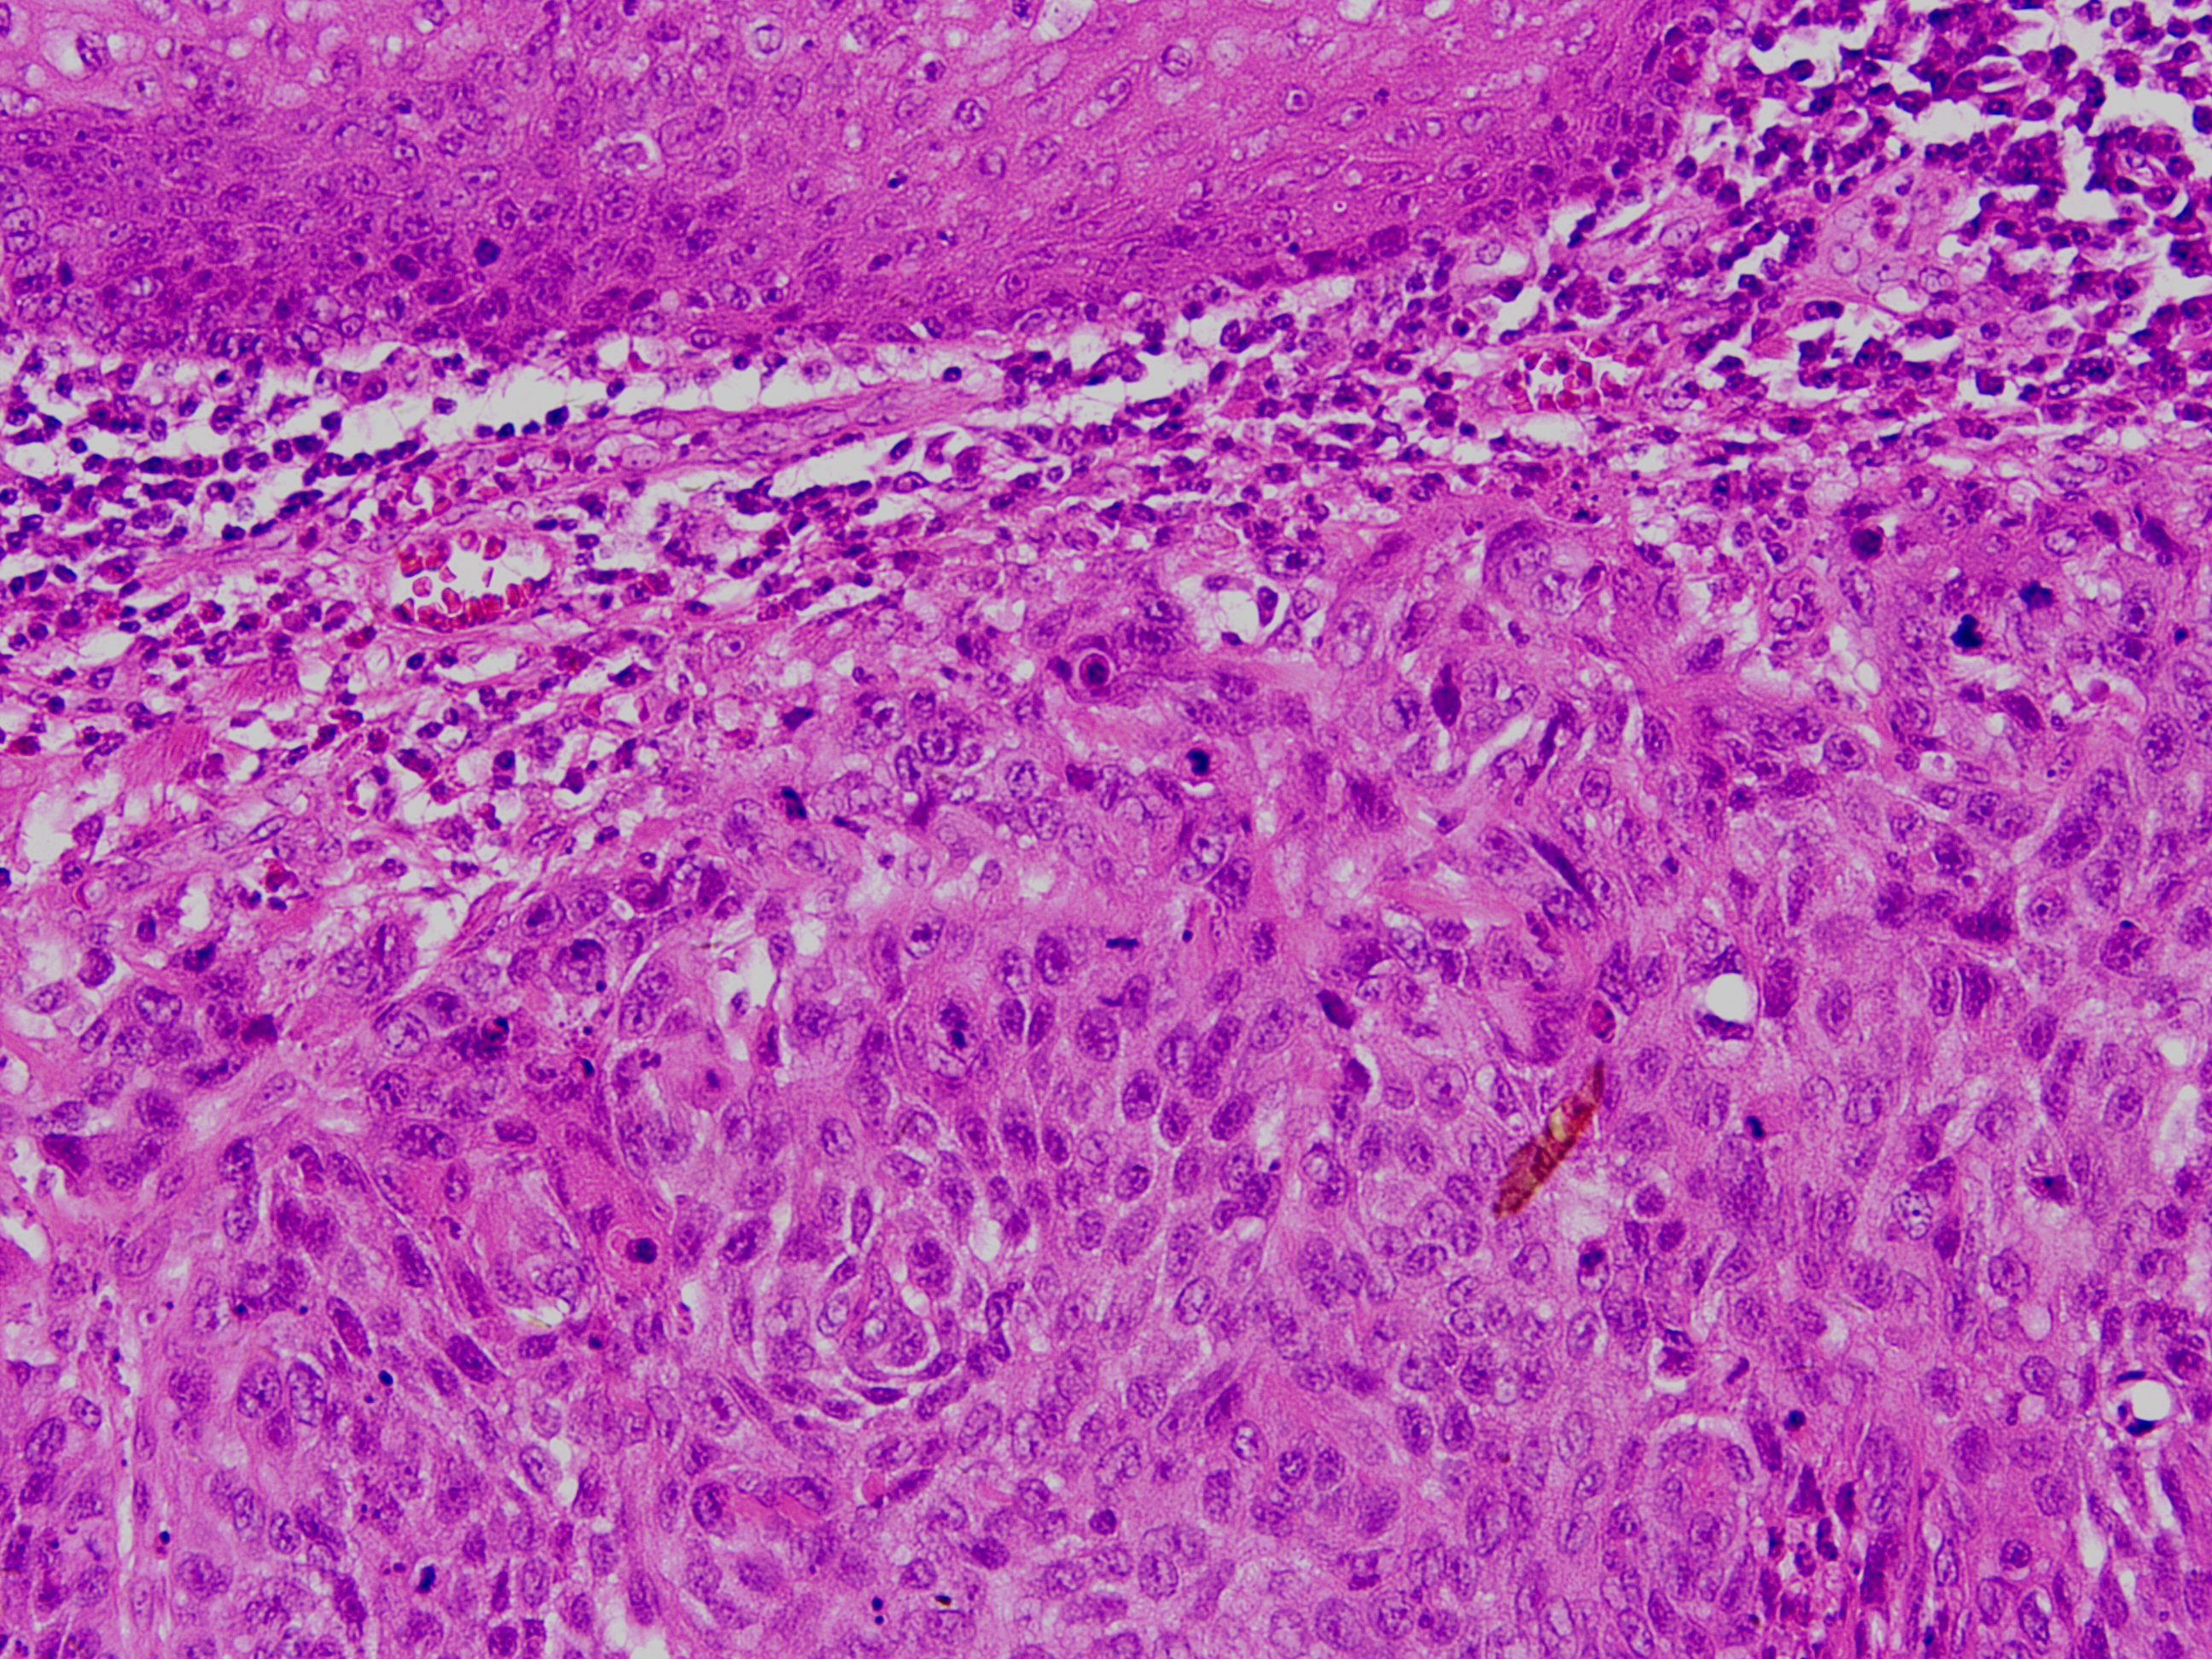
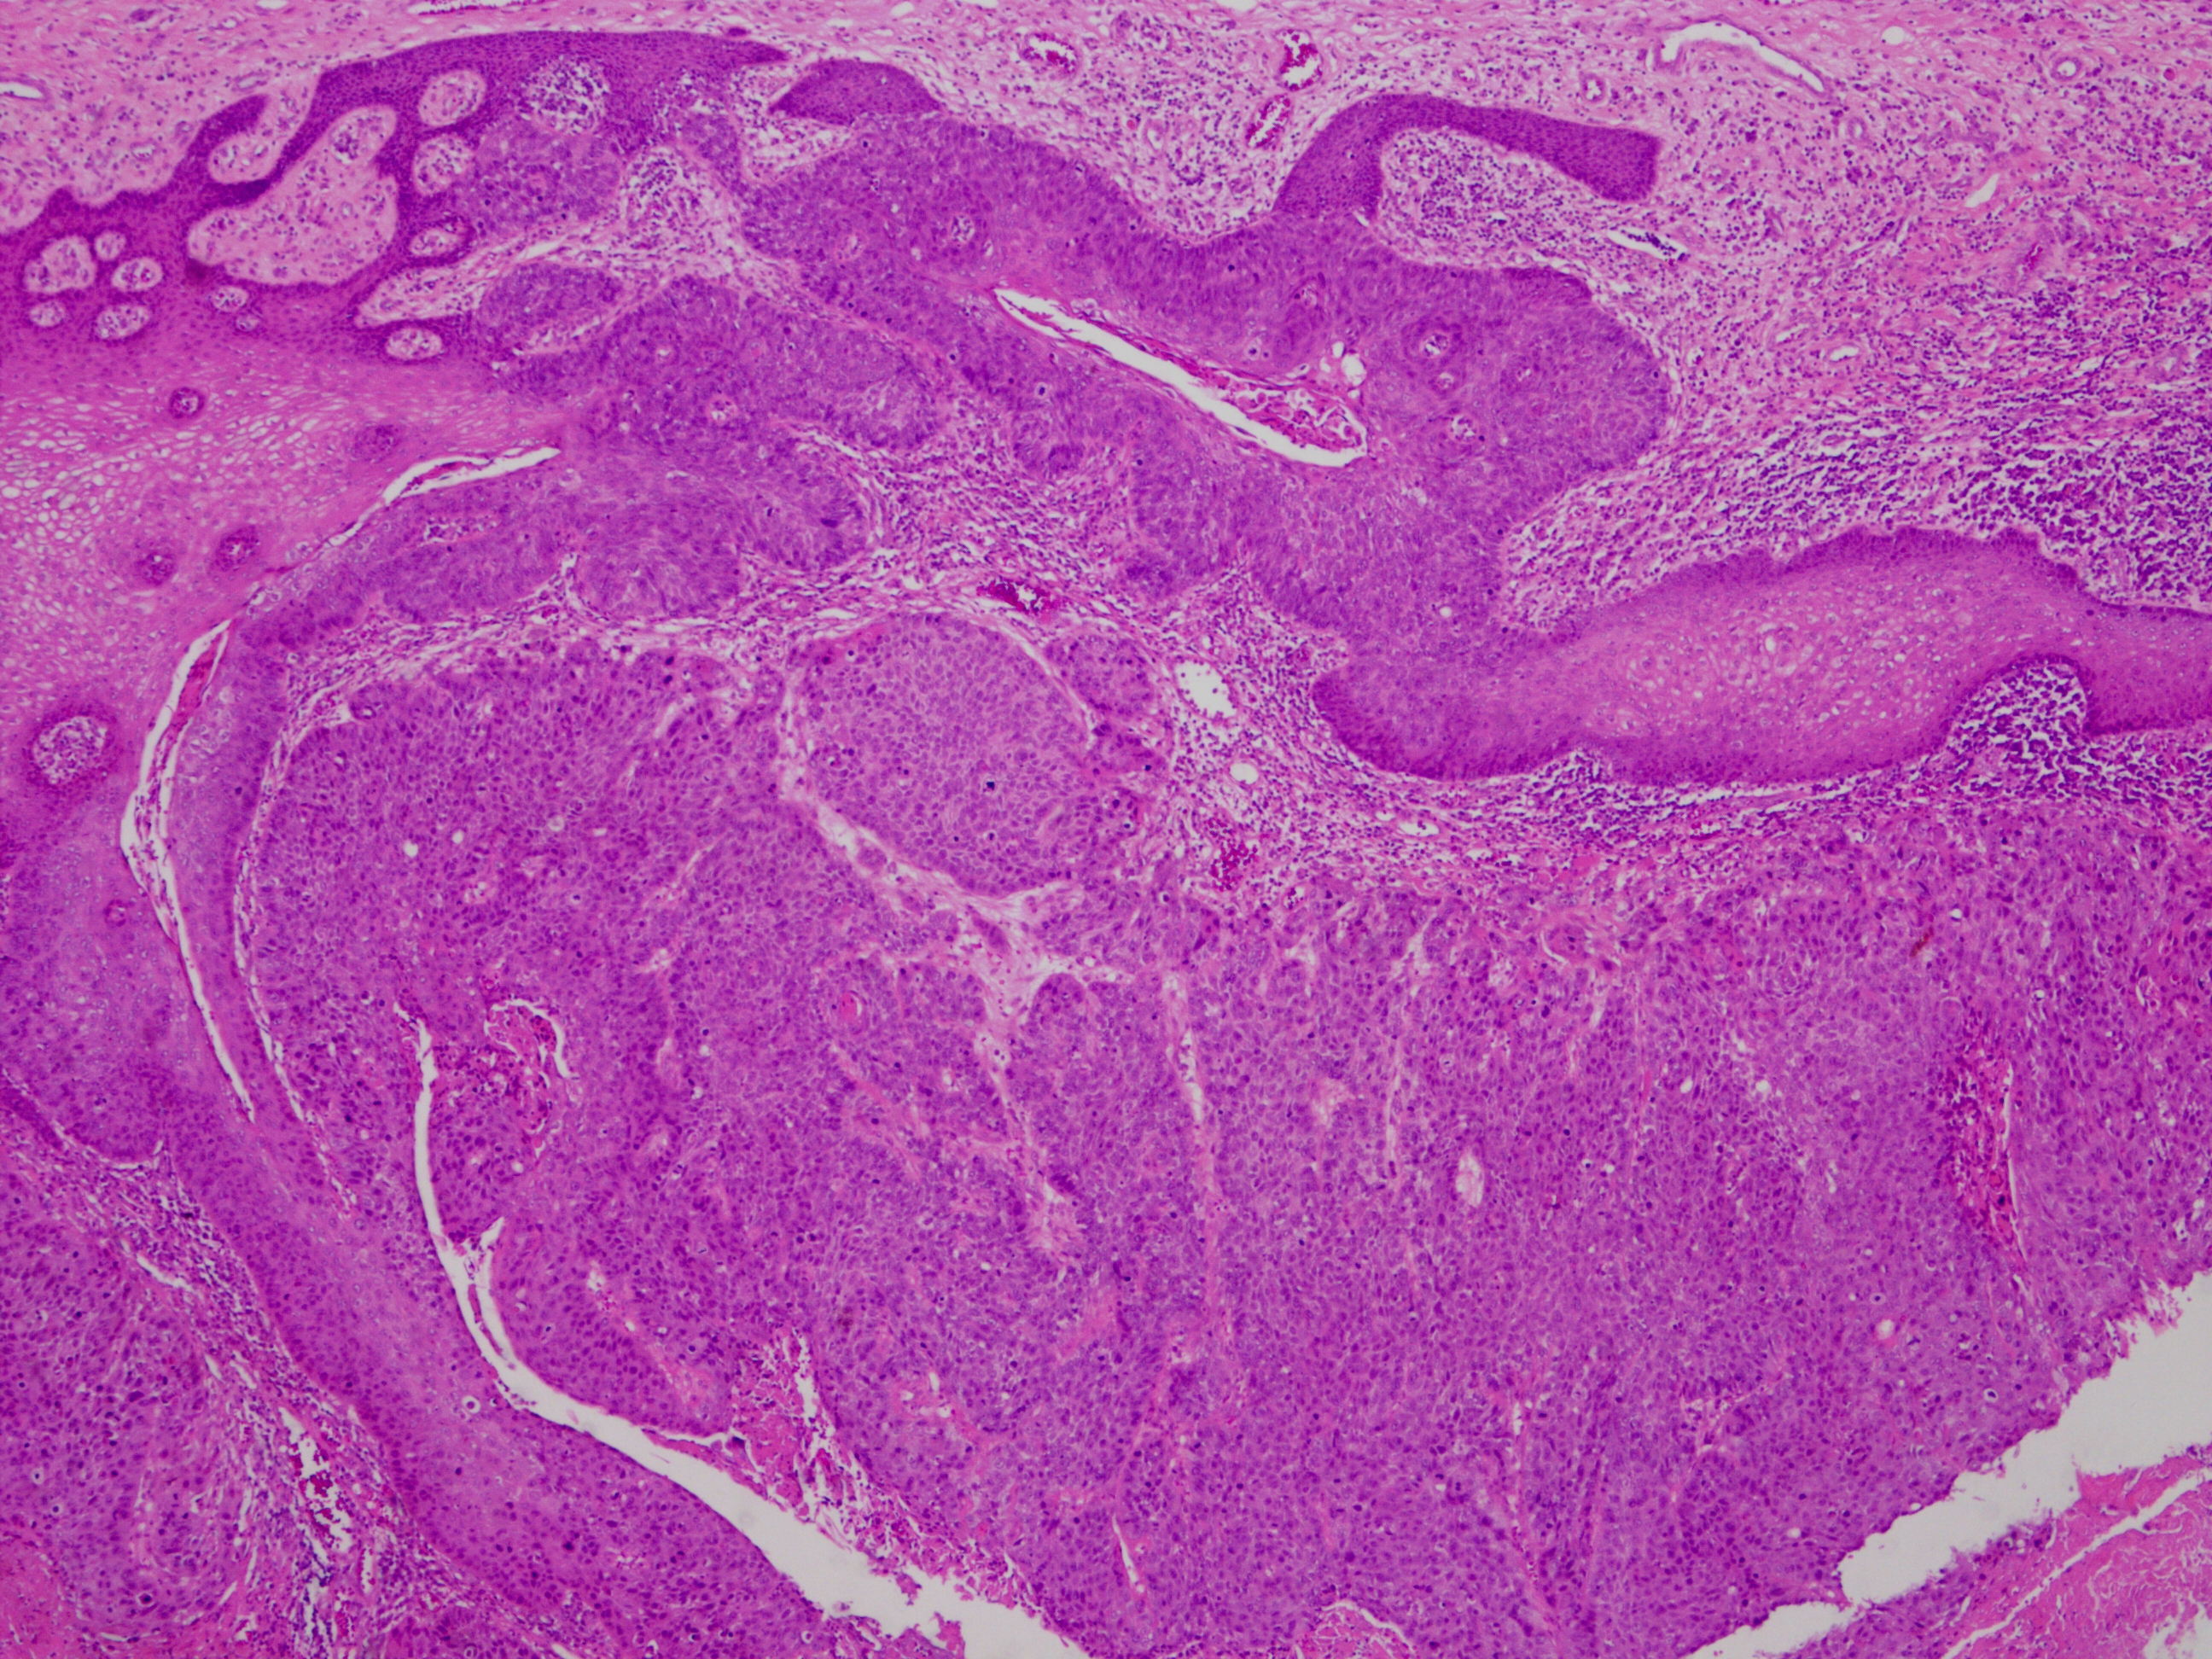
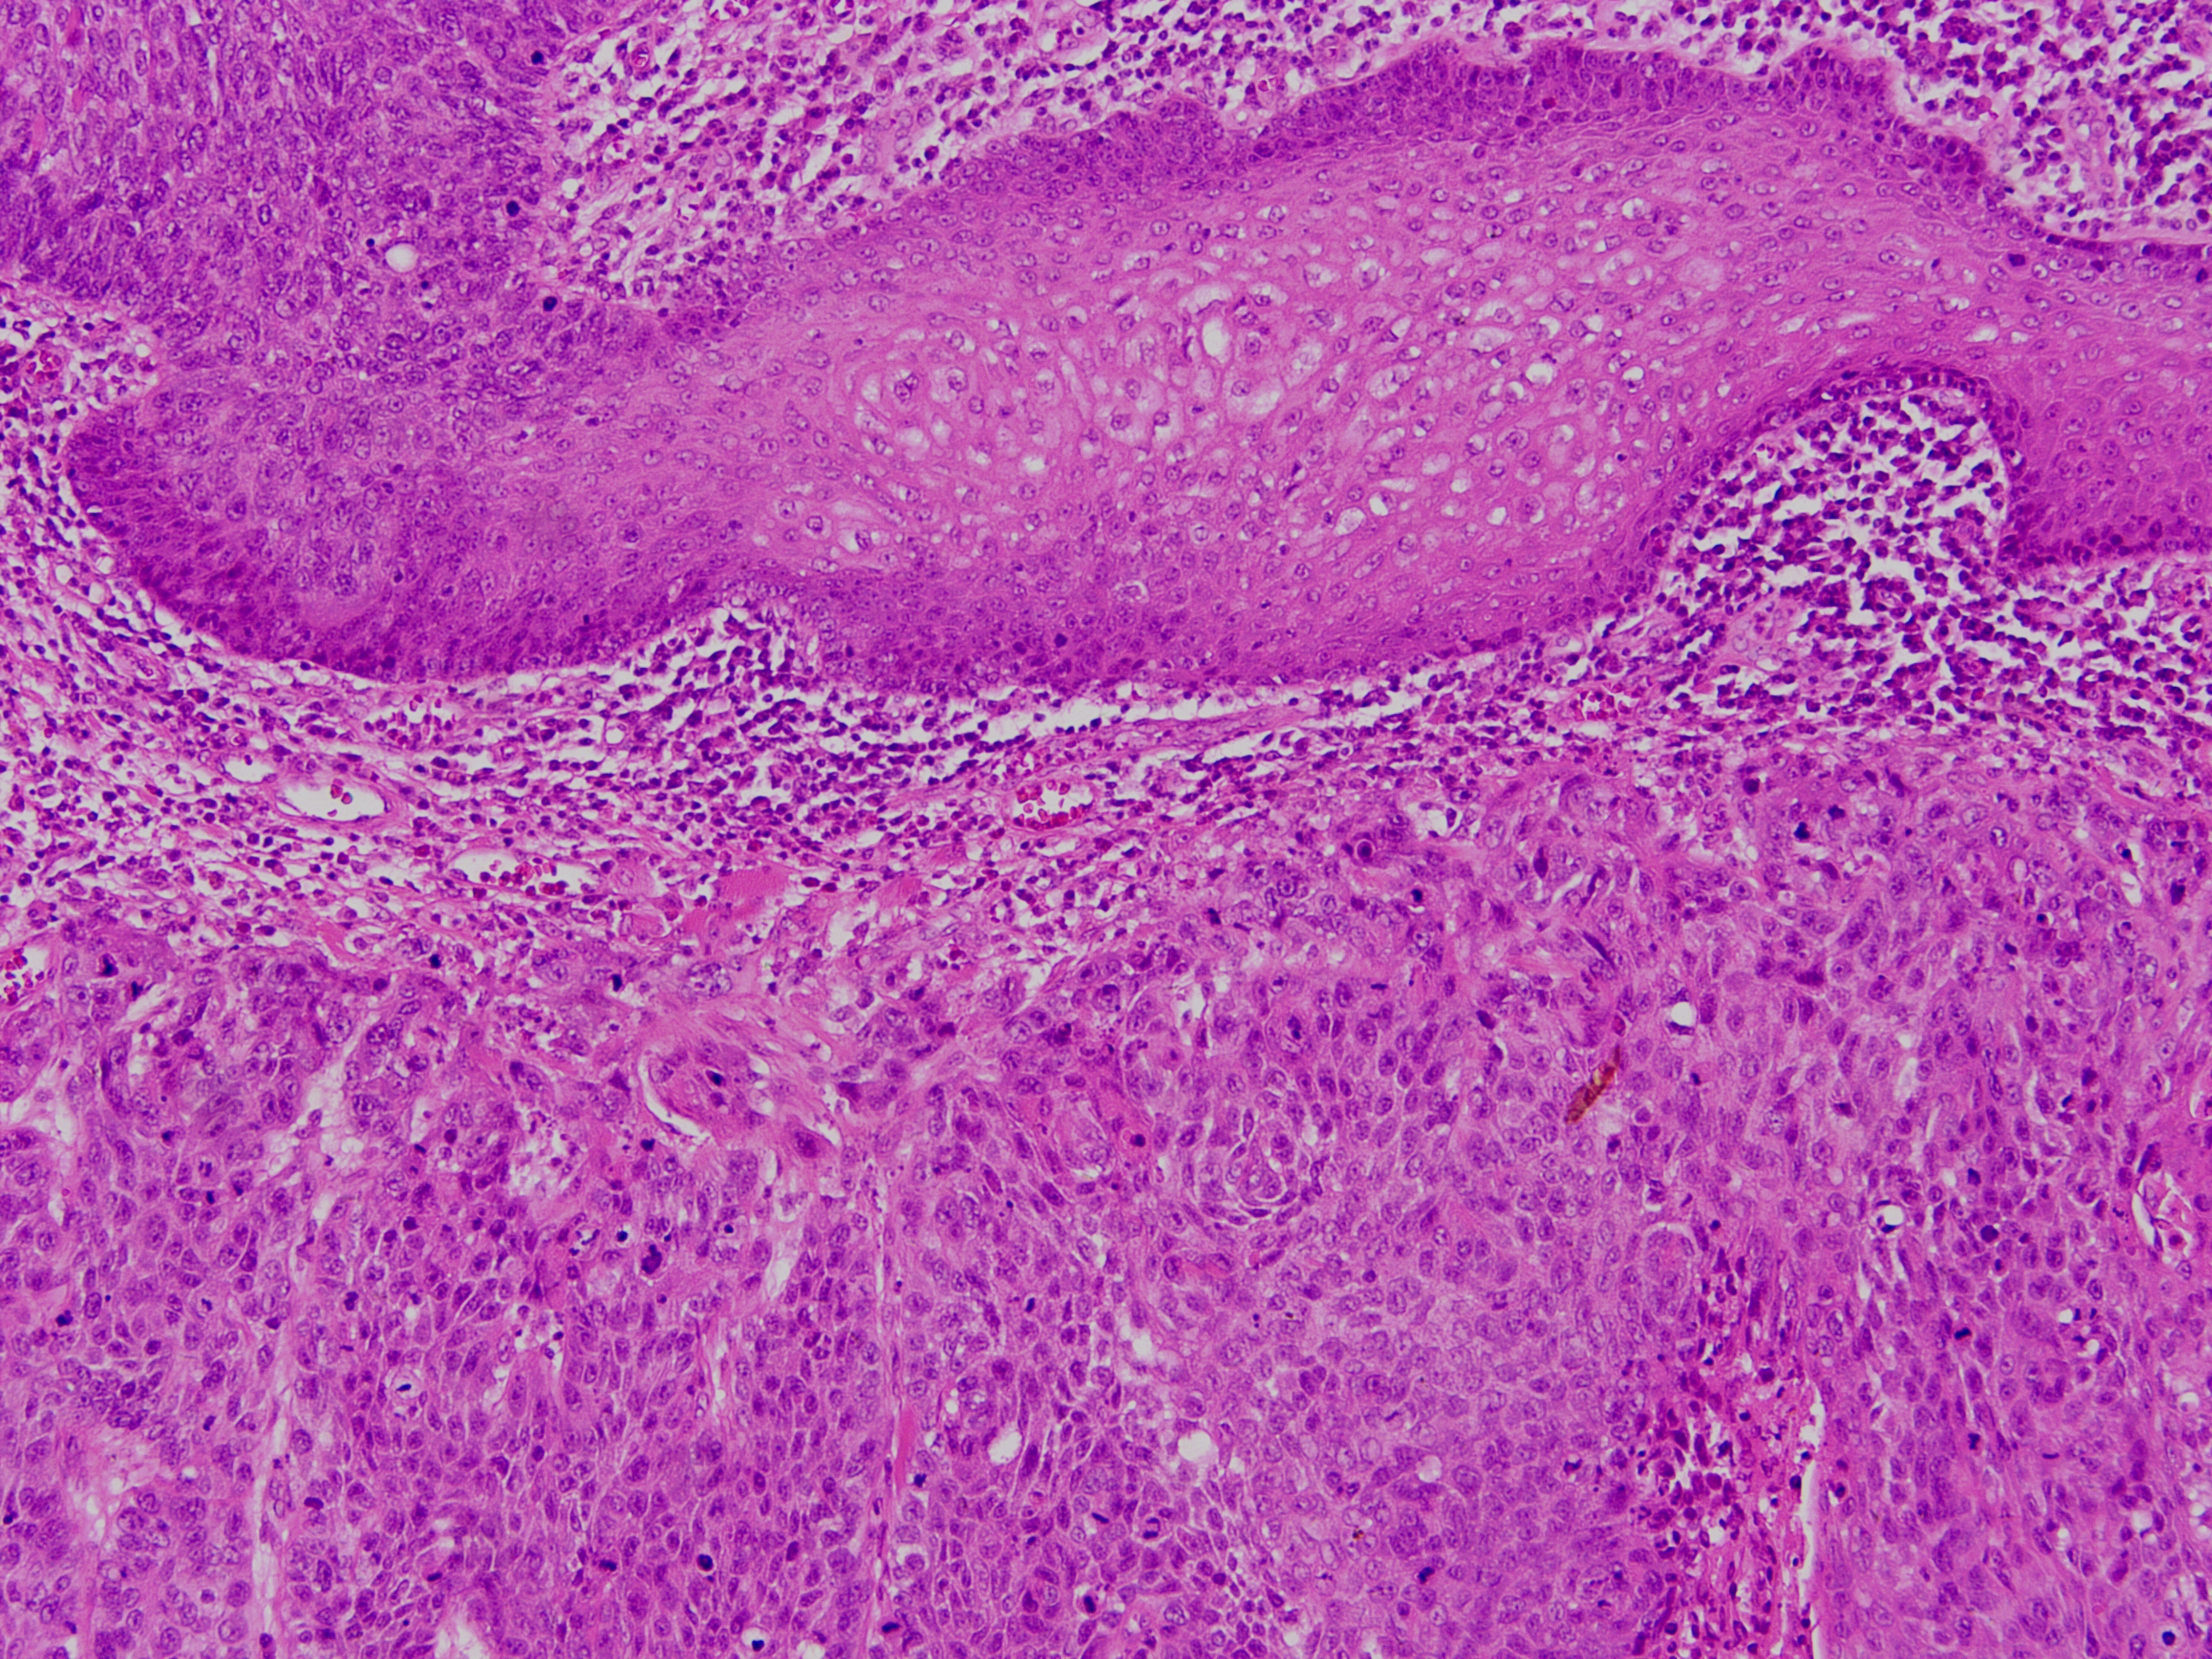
Formalin-fixed, paraffin-embedded tissue from the tongue, stained with H&E; three microscope photos from the lesion at ×200, ×40 and ×100, in that order.
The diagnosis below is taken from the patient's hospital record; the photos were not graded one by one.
Pathology gave a diagnosis of moderately differentiated squamous cell carcinoma of the tongue.